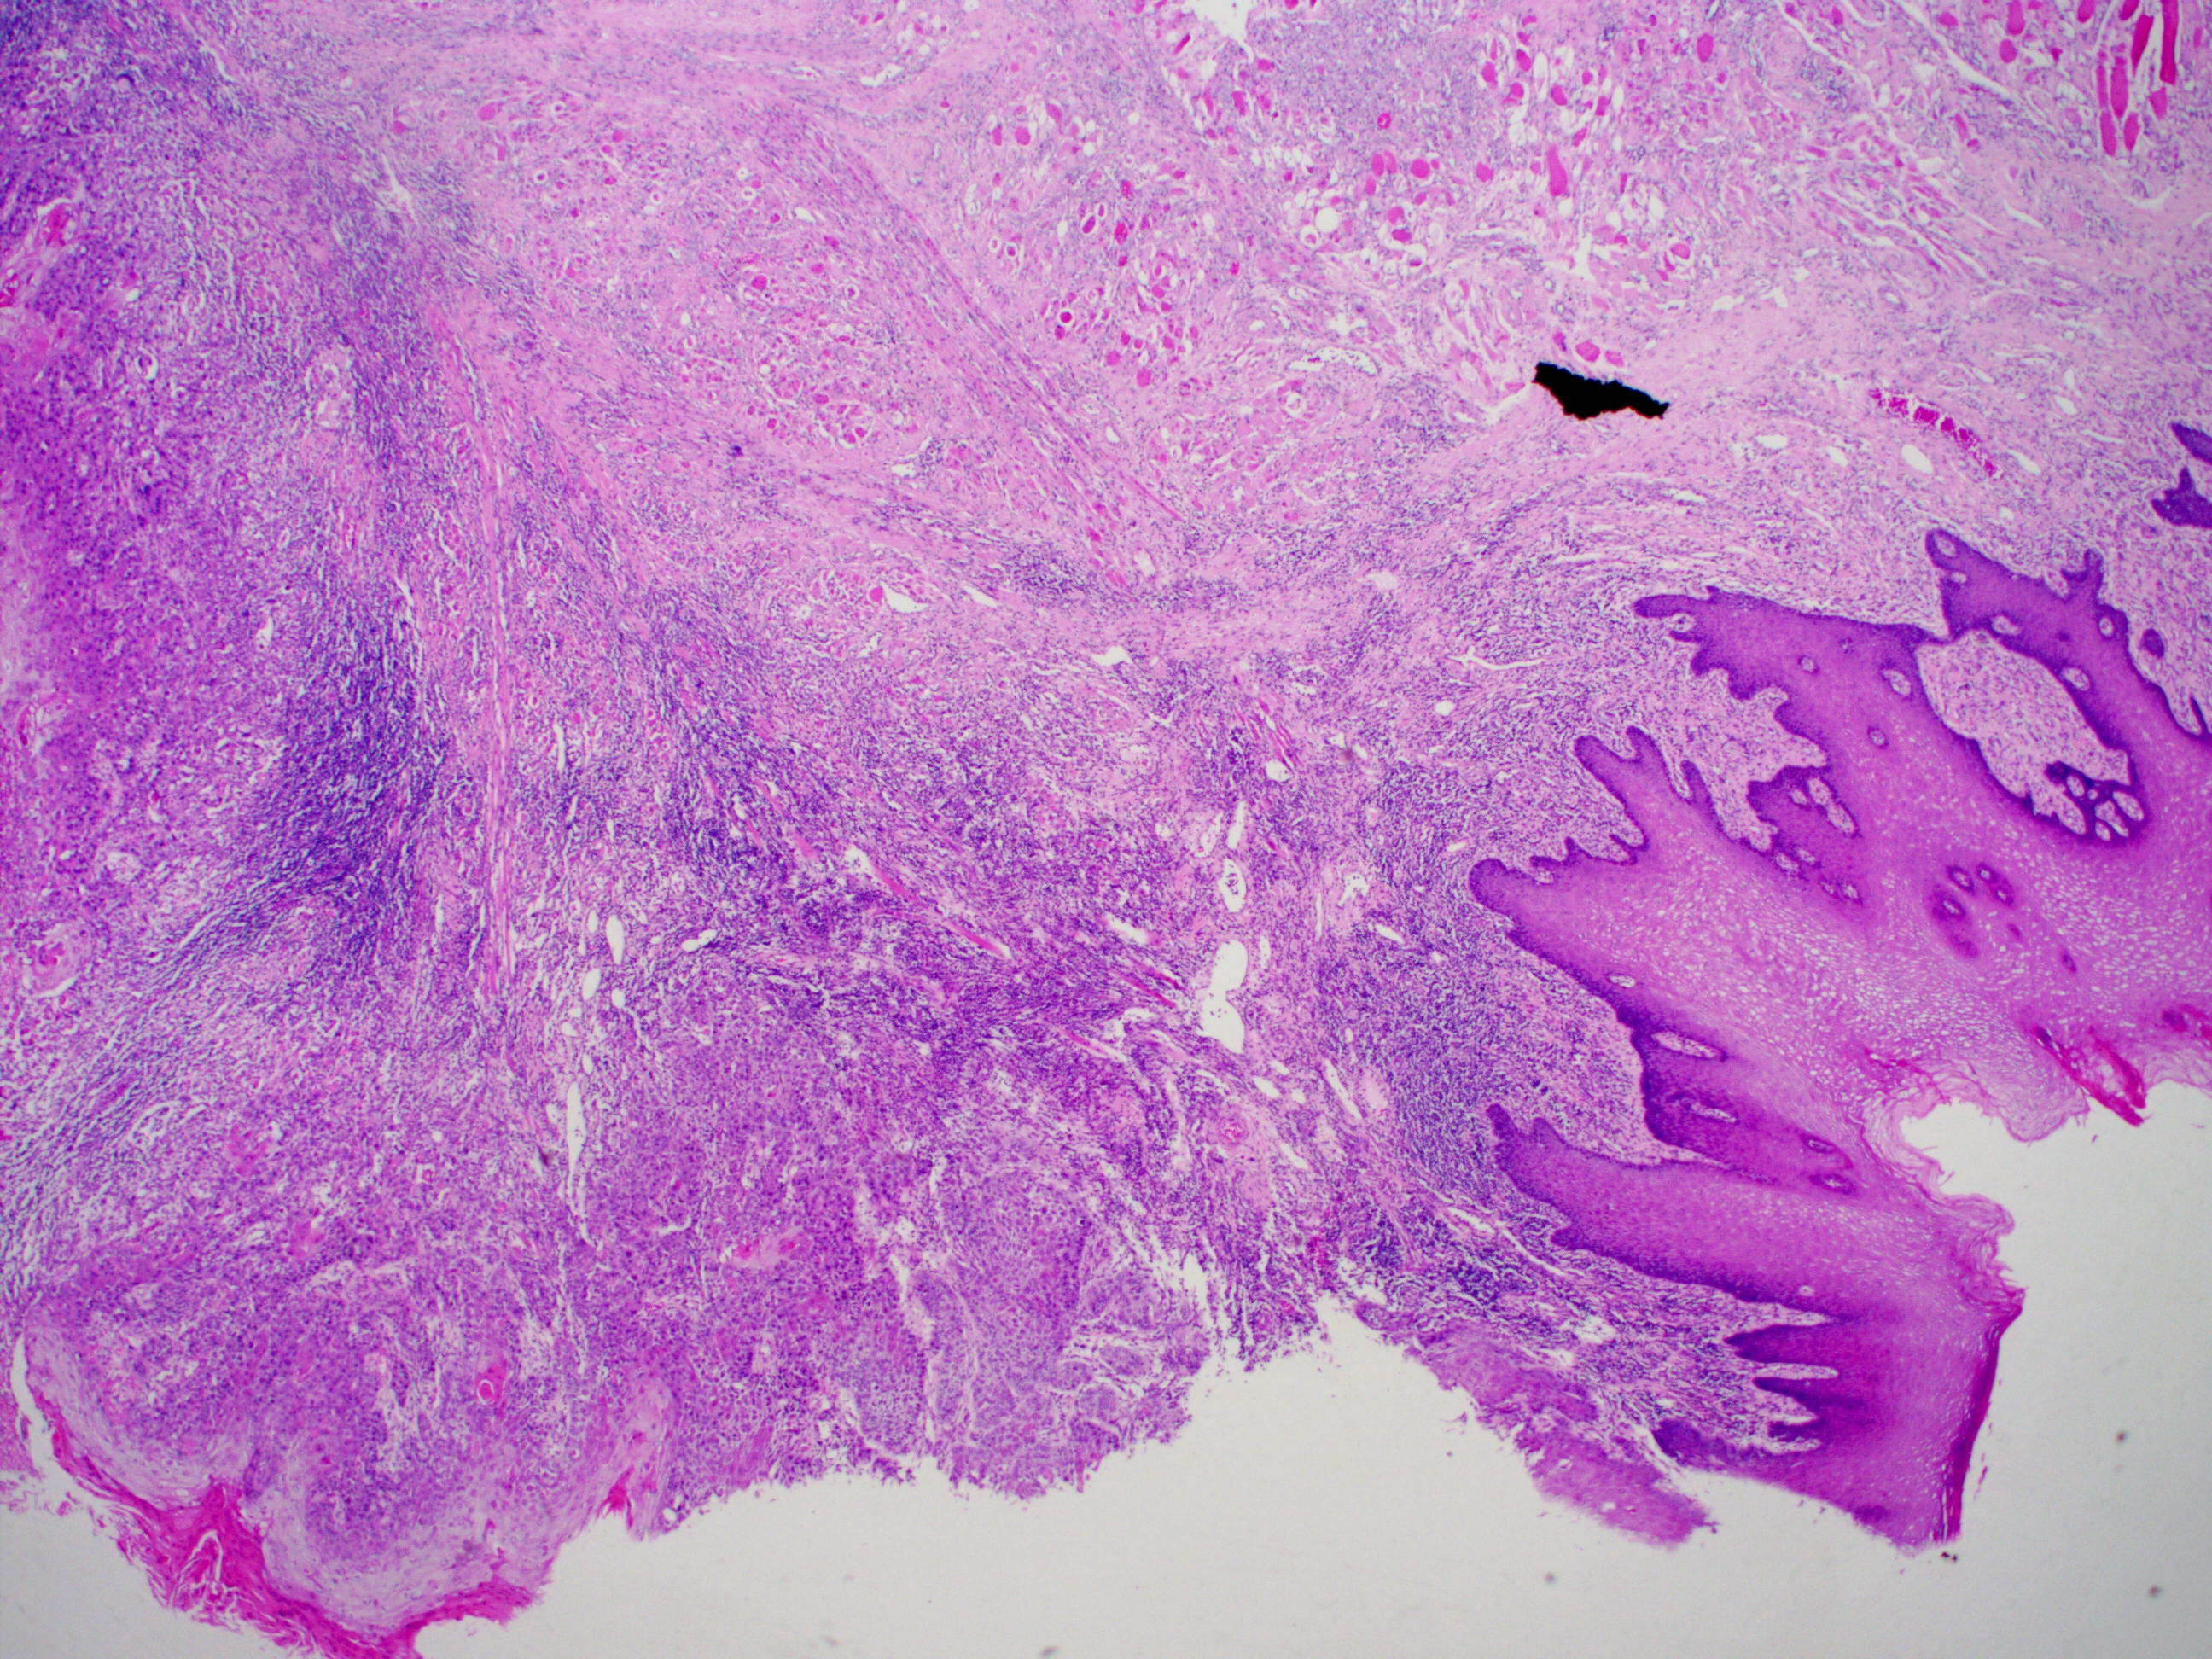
Above: 2× objective.
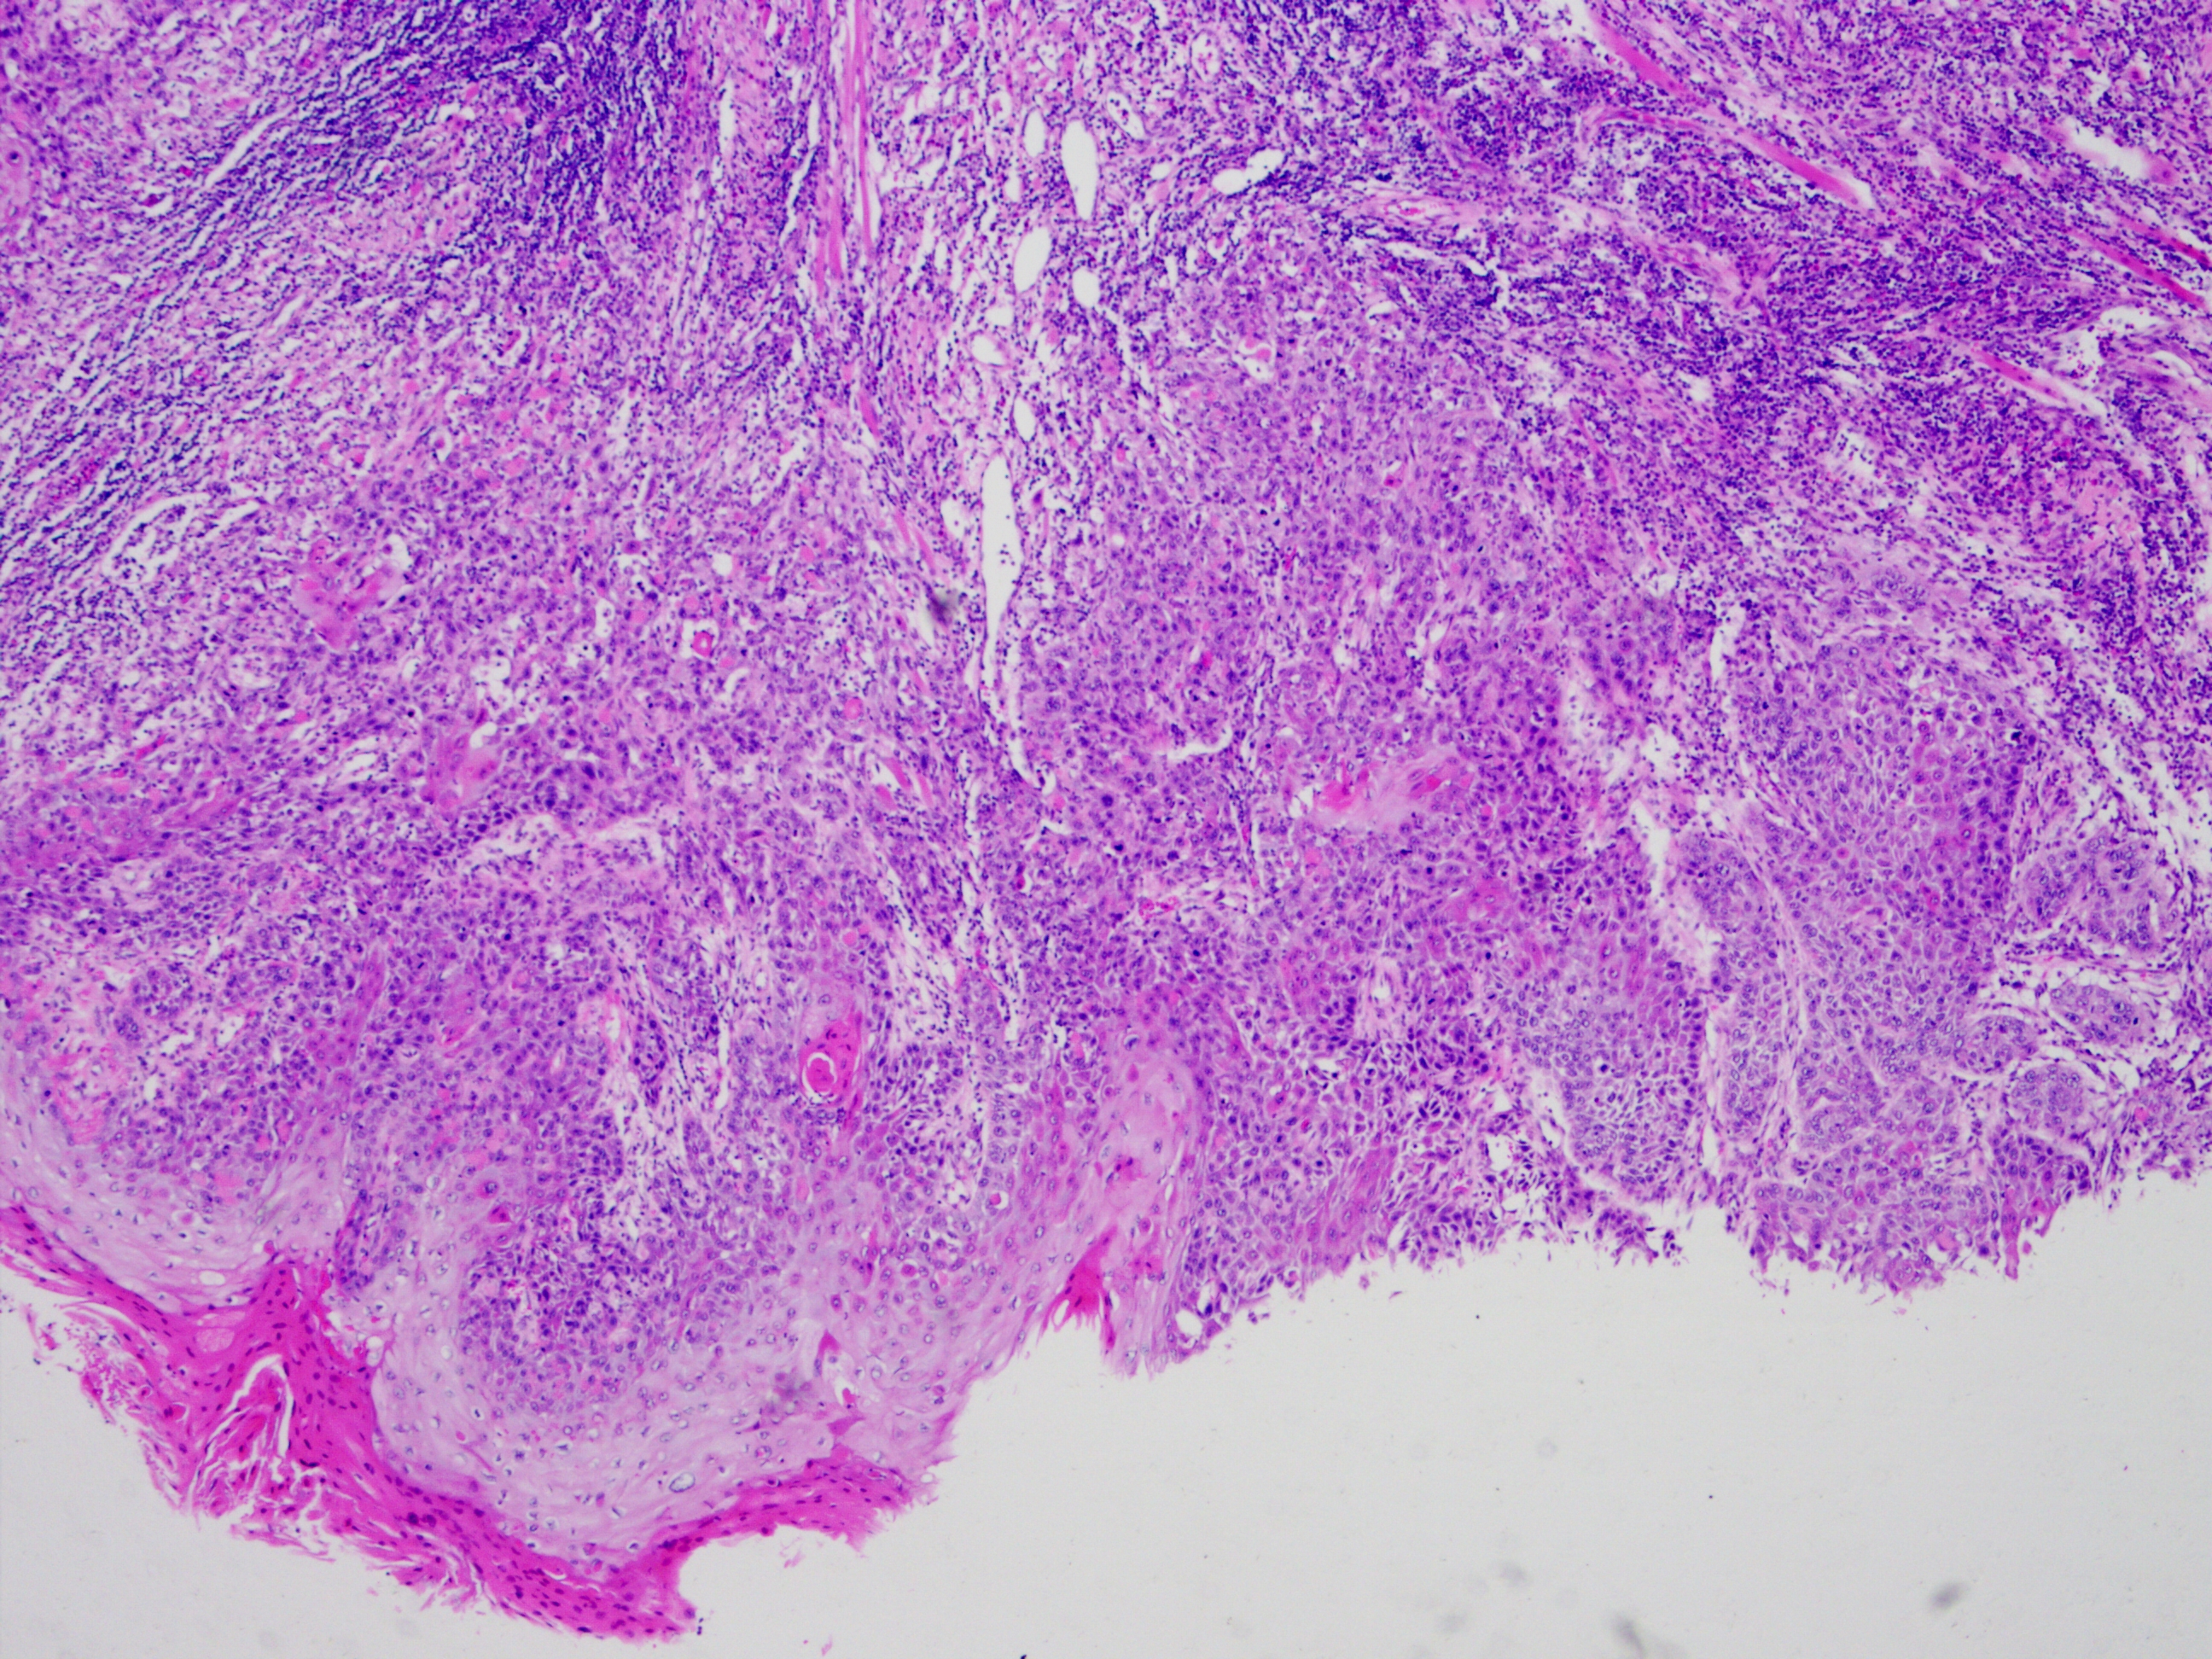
Above: 4× objective.
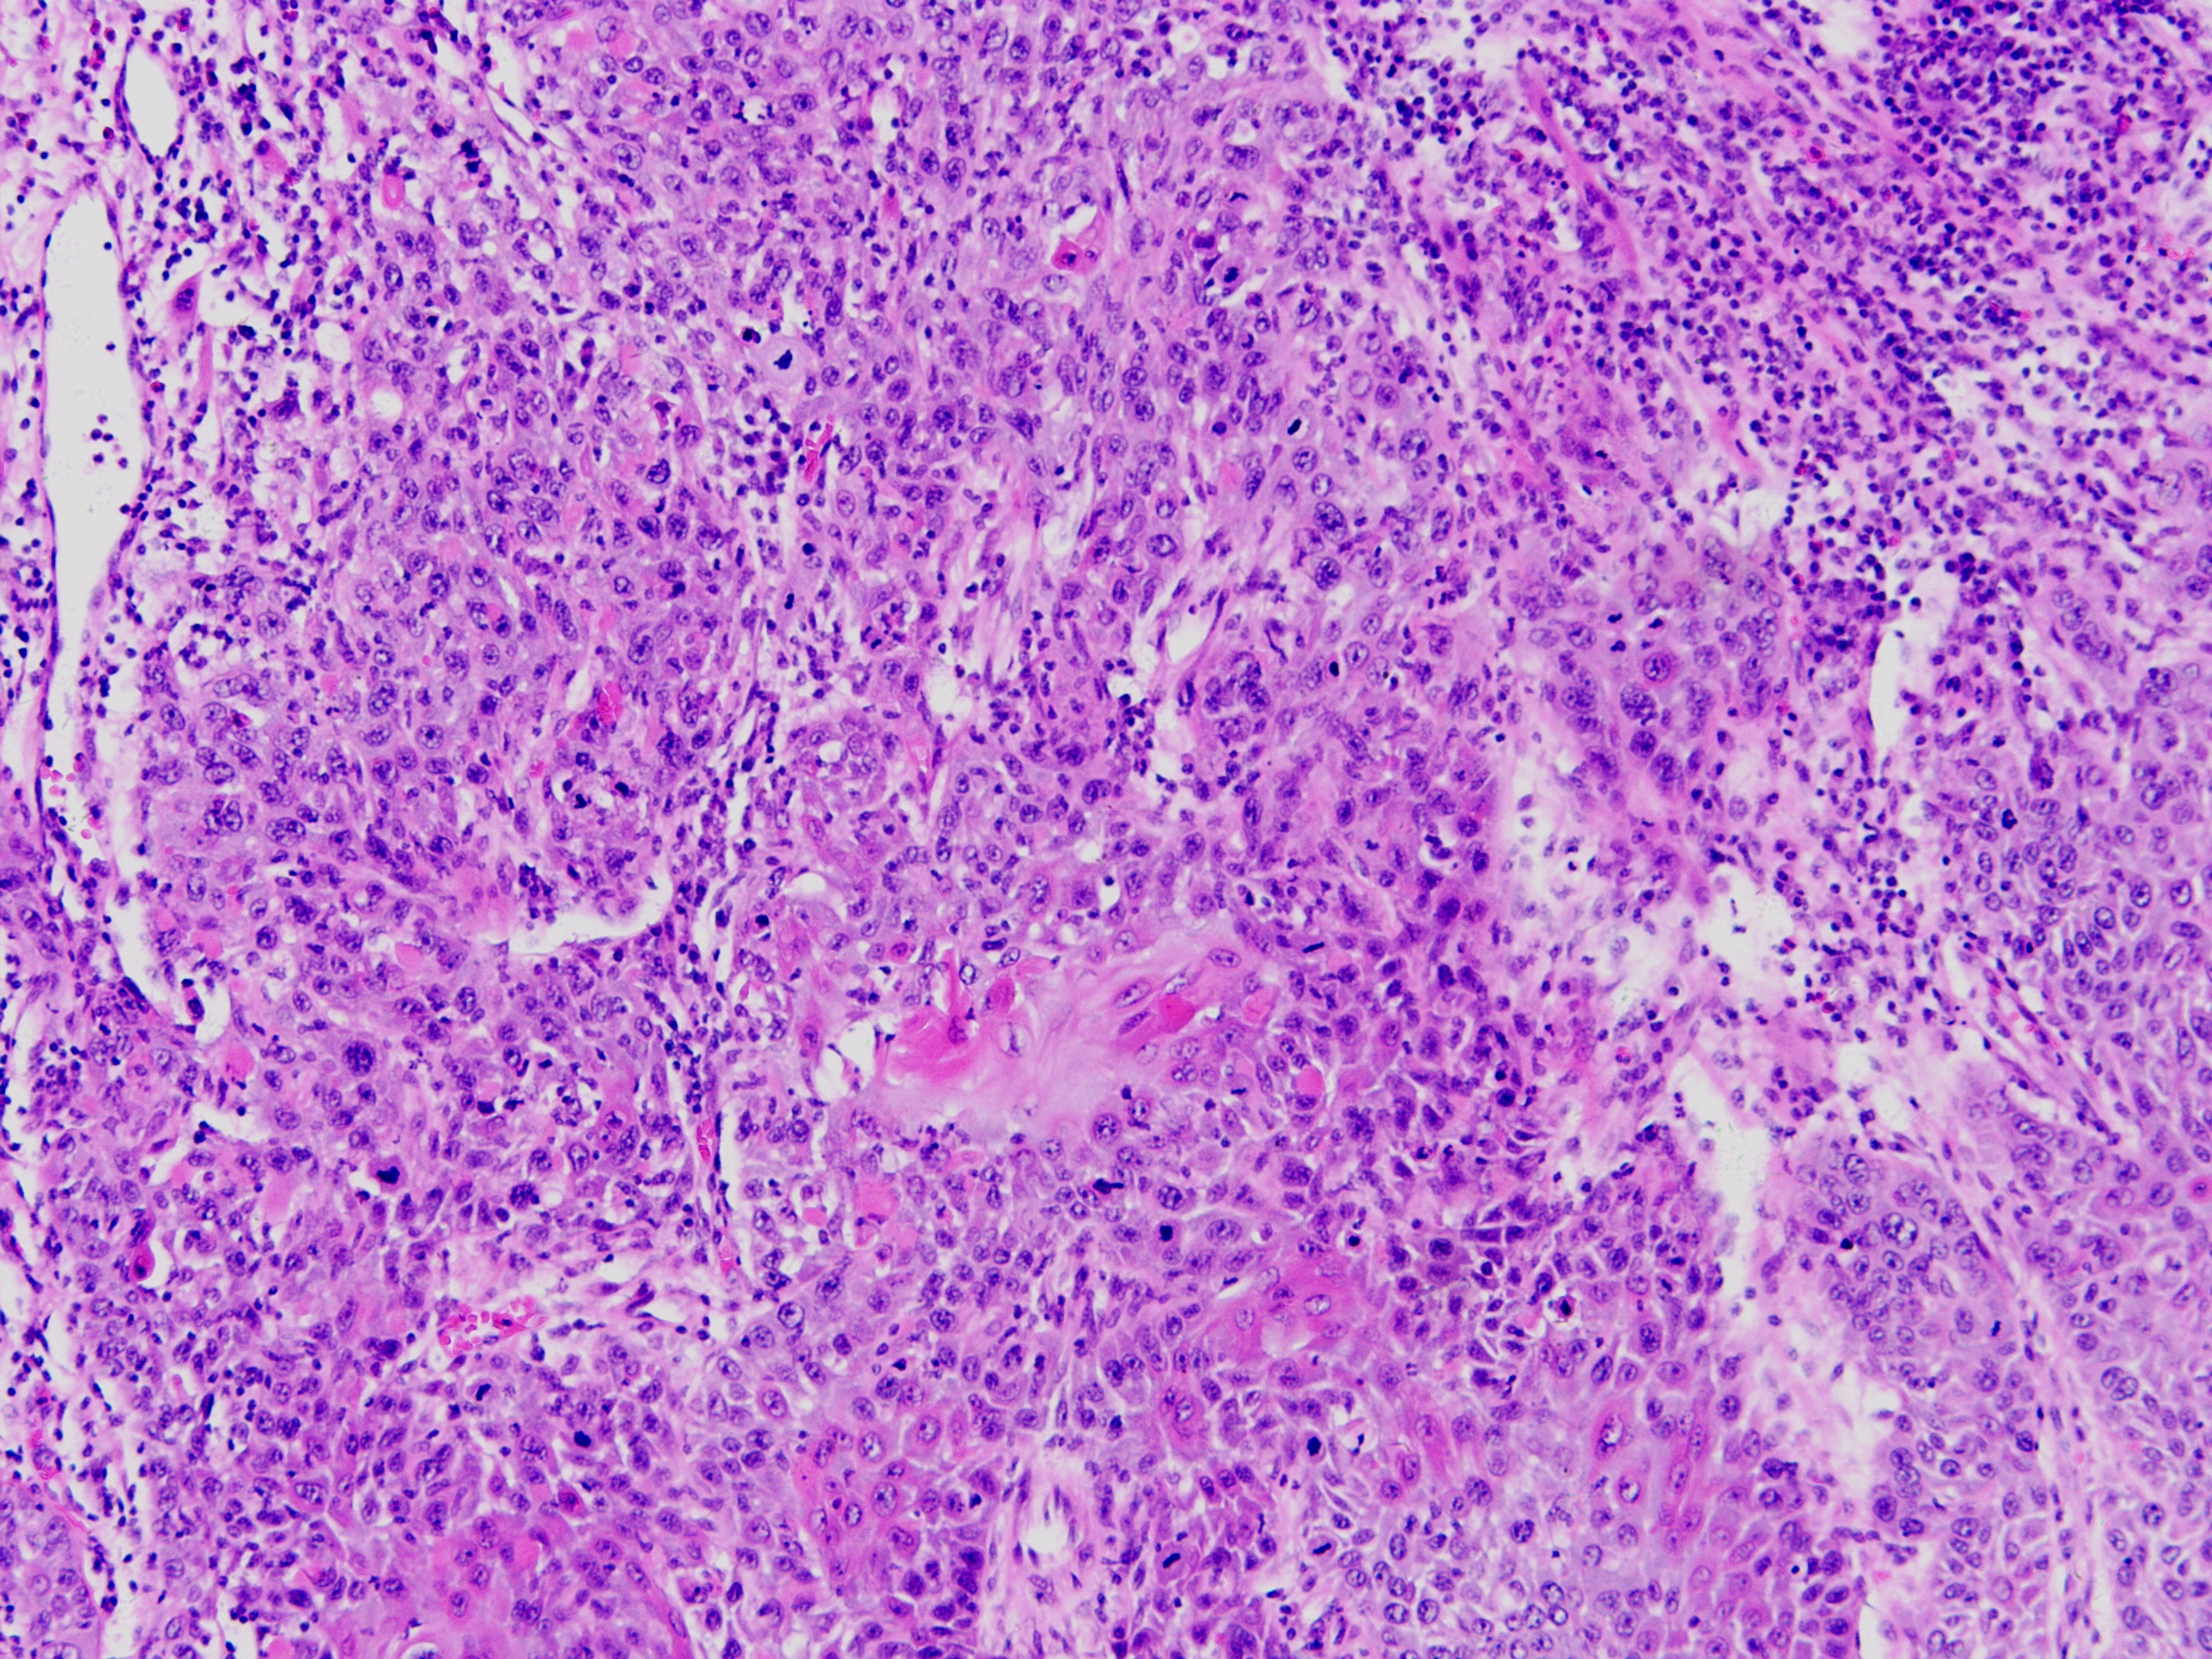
Above: 10× objective.
H&E-stained tissue from a patient who had surgery for a lesion of the tongue. The photos show the lesion.
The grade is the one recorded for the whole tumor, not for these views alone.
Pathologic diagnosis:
Moderately differentiated squamous cell carcinoma (G2).